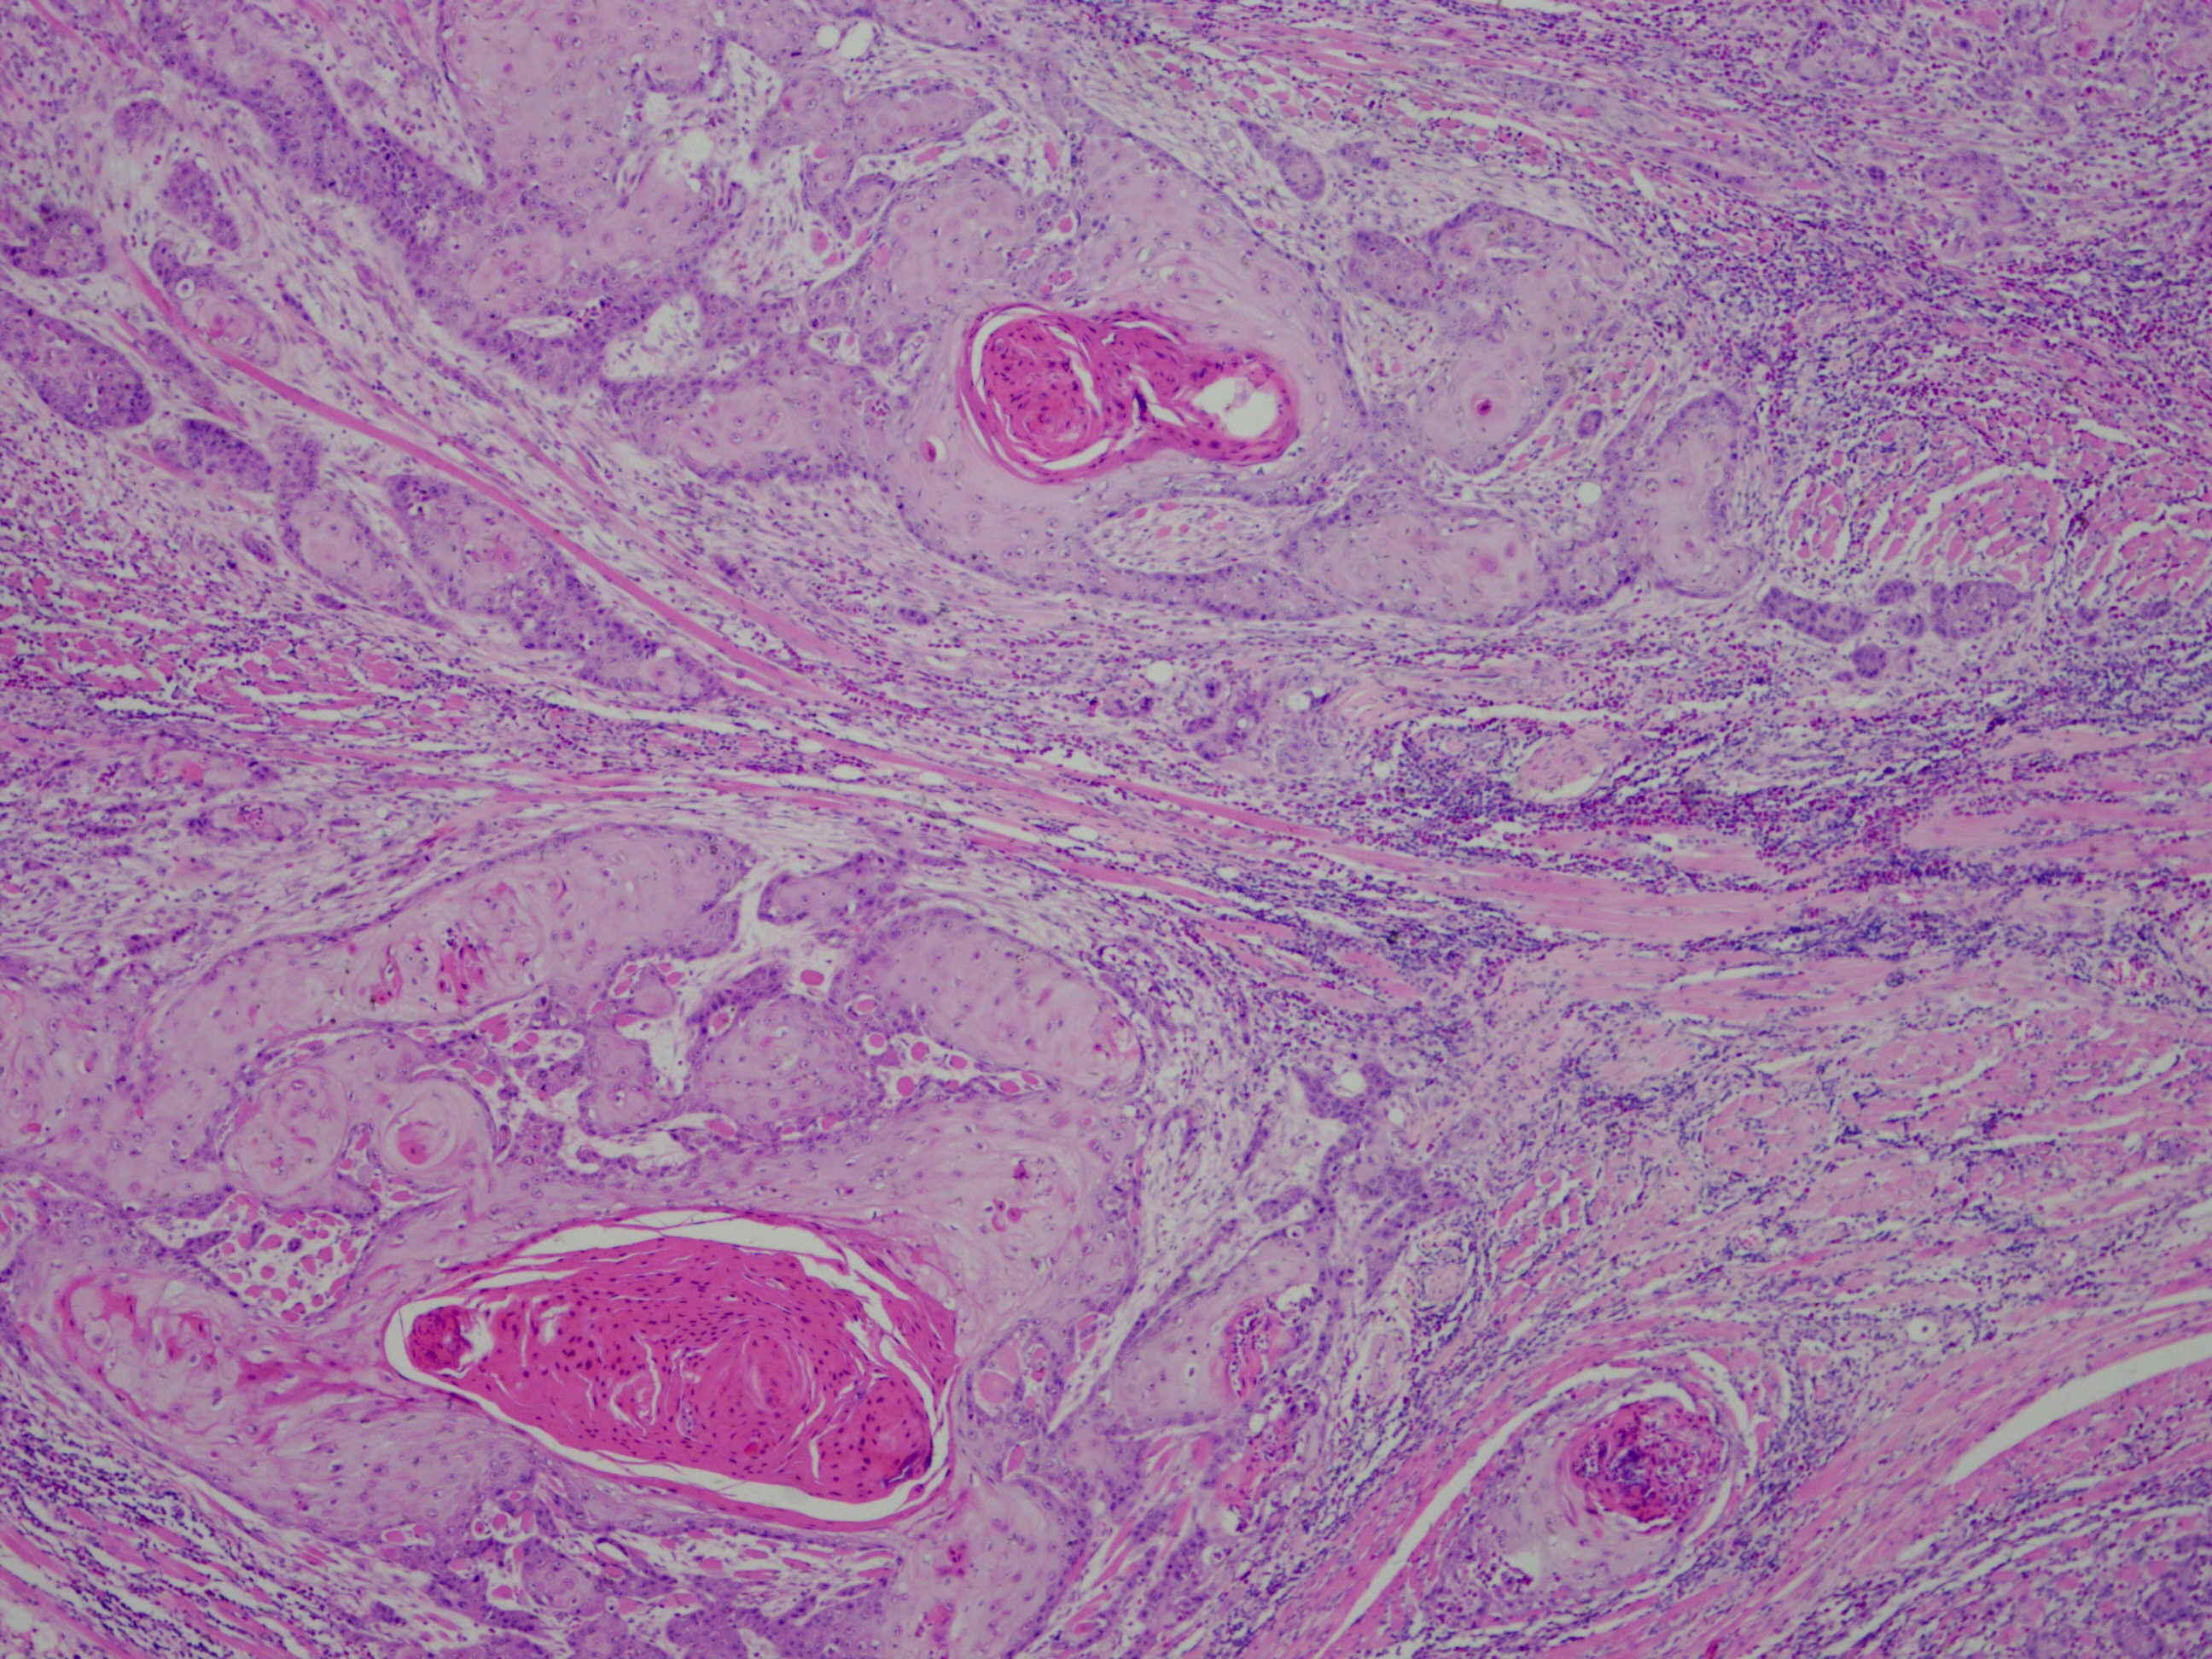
Above: total magnification 40×.
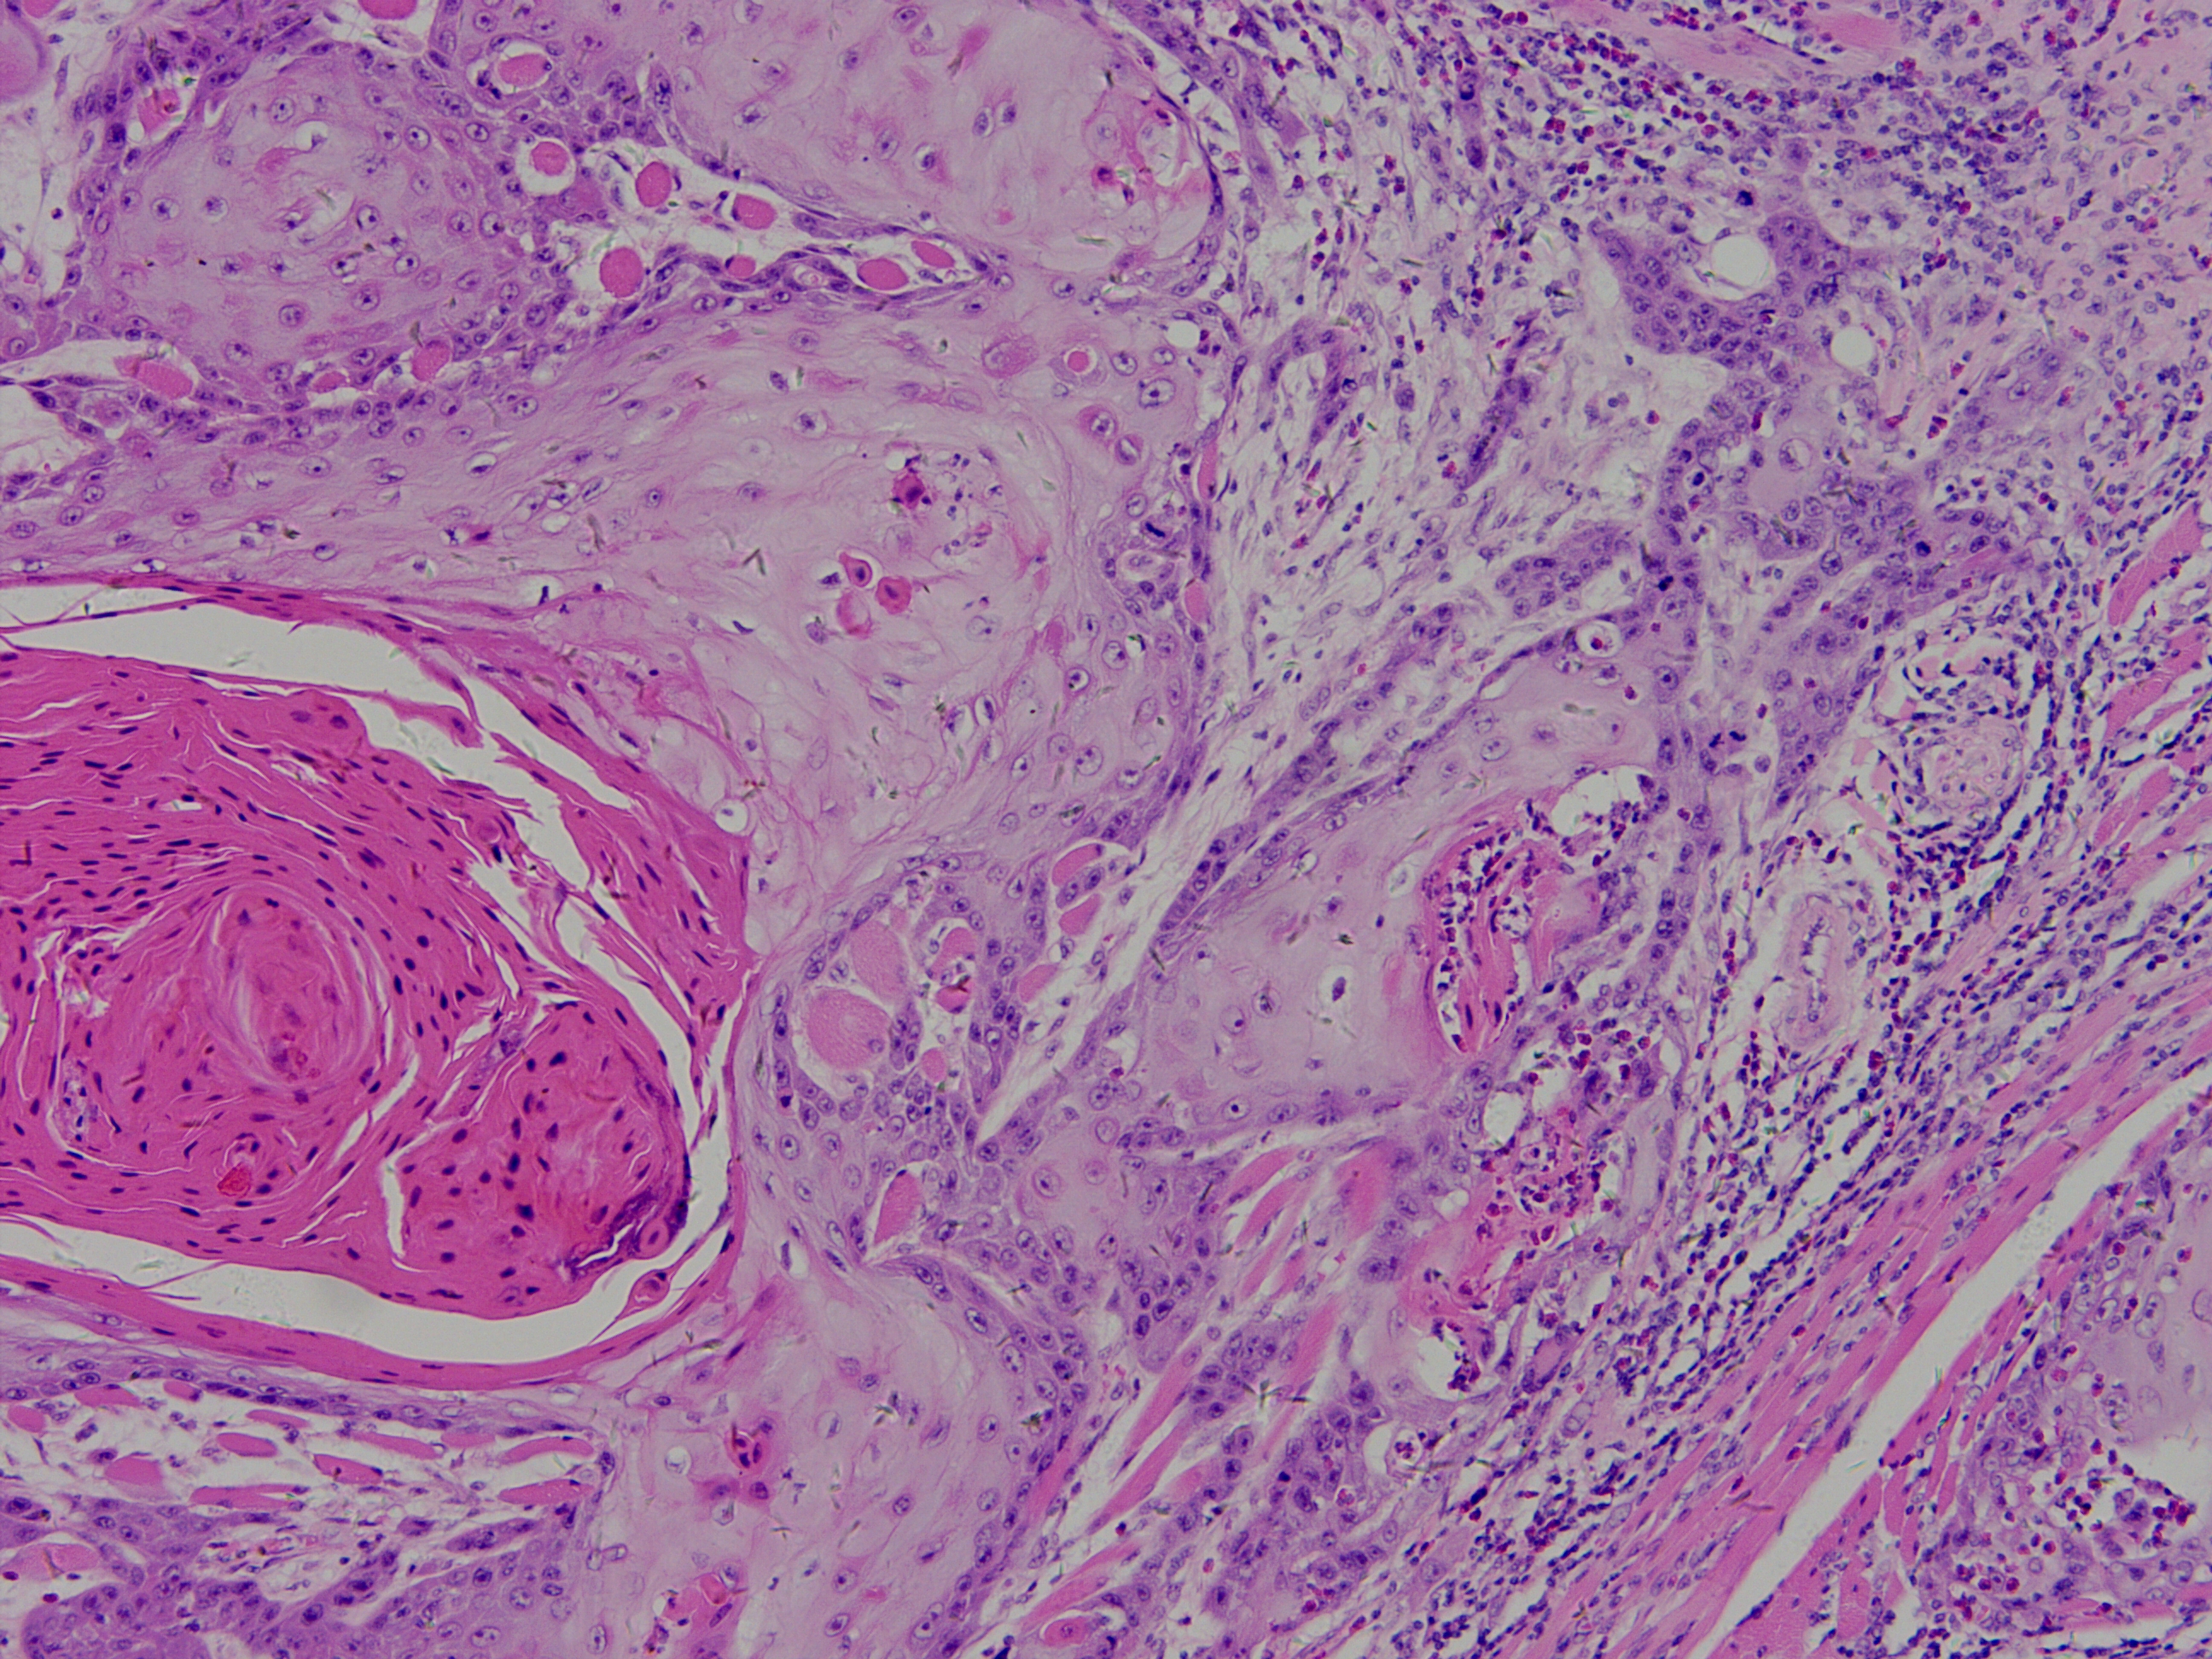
Above: total magnification 100×.
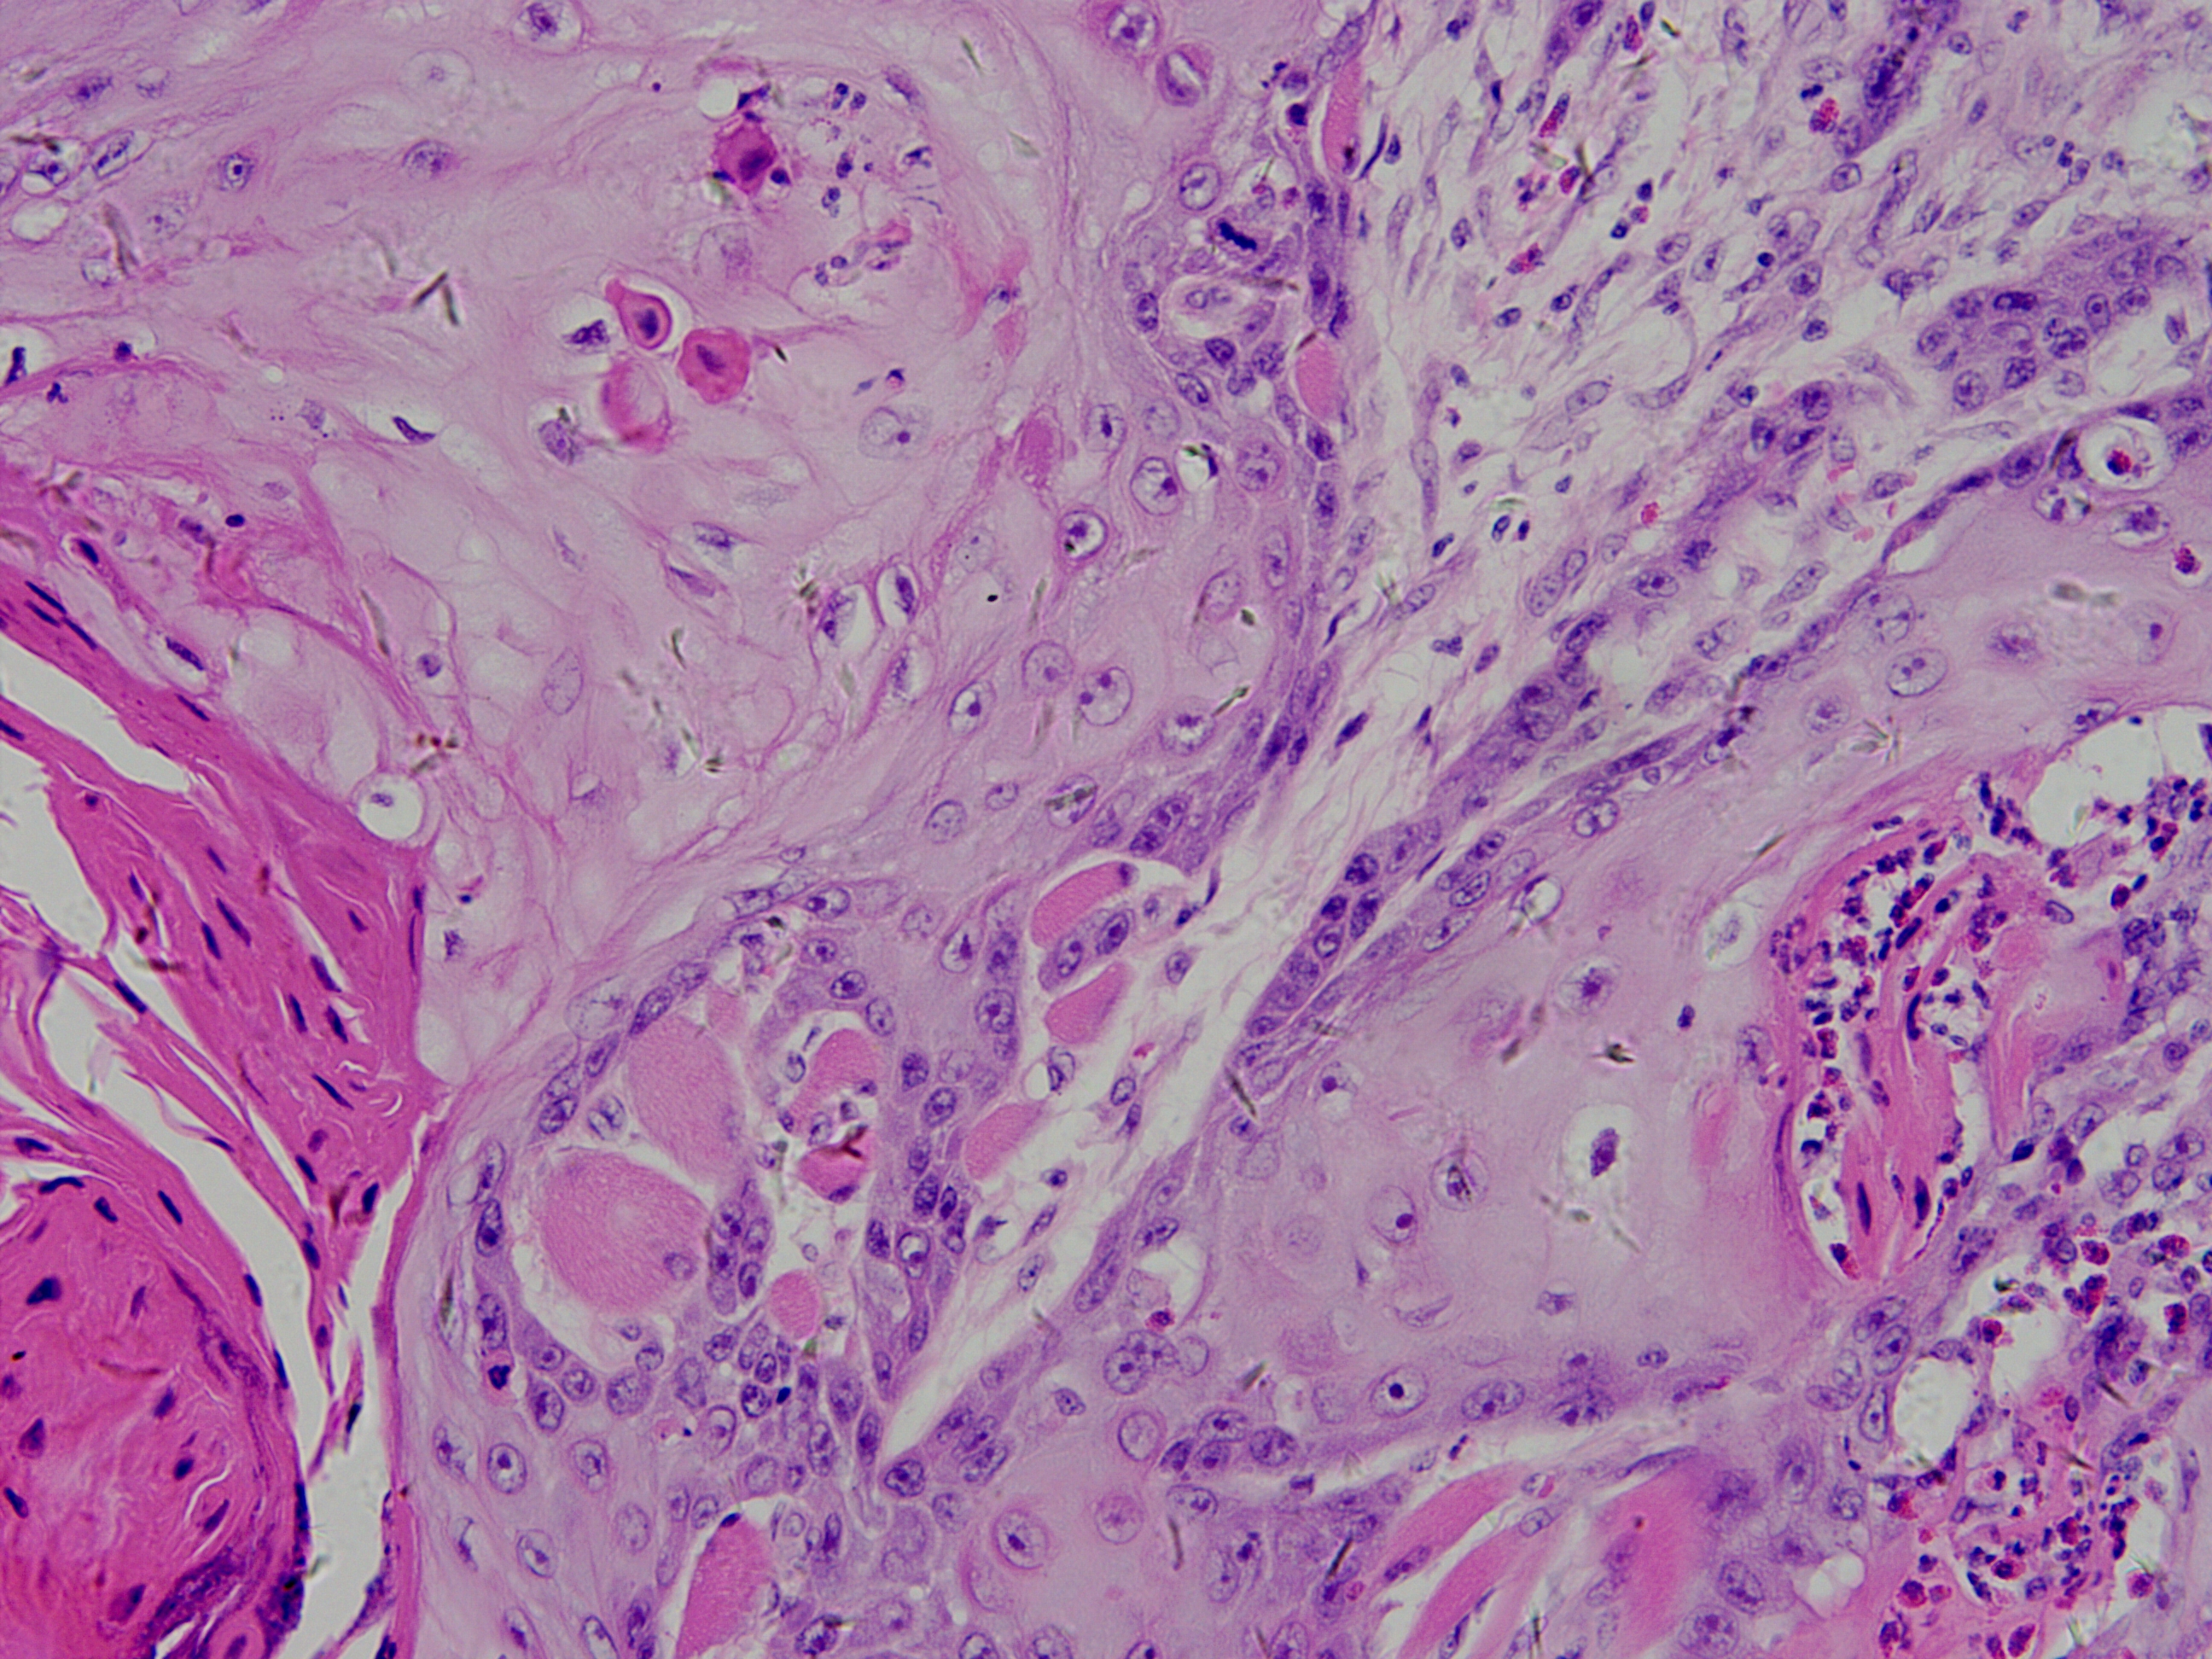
Above: total magnification 200×.
Light microscopy, hematoxylin and eosin stain, tissue from the tongue. In view is the central part of the tumor.
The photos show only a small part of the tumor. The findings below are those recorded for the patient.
Pathology gave a diagnosis of well differentiated squamous cell carcinoma (G1). The record notes regional lymph node metastasis. The record shows no perineural invasion (PNI) or intravascular tumor emboli. The surgical margin was recorded as negative.